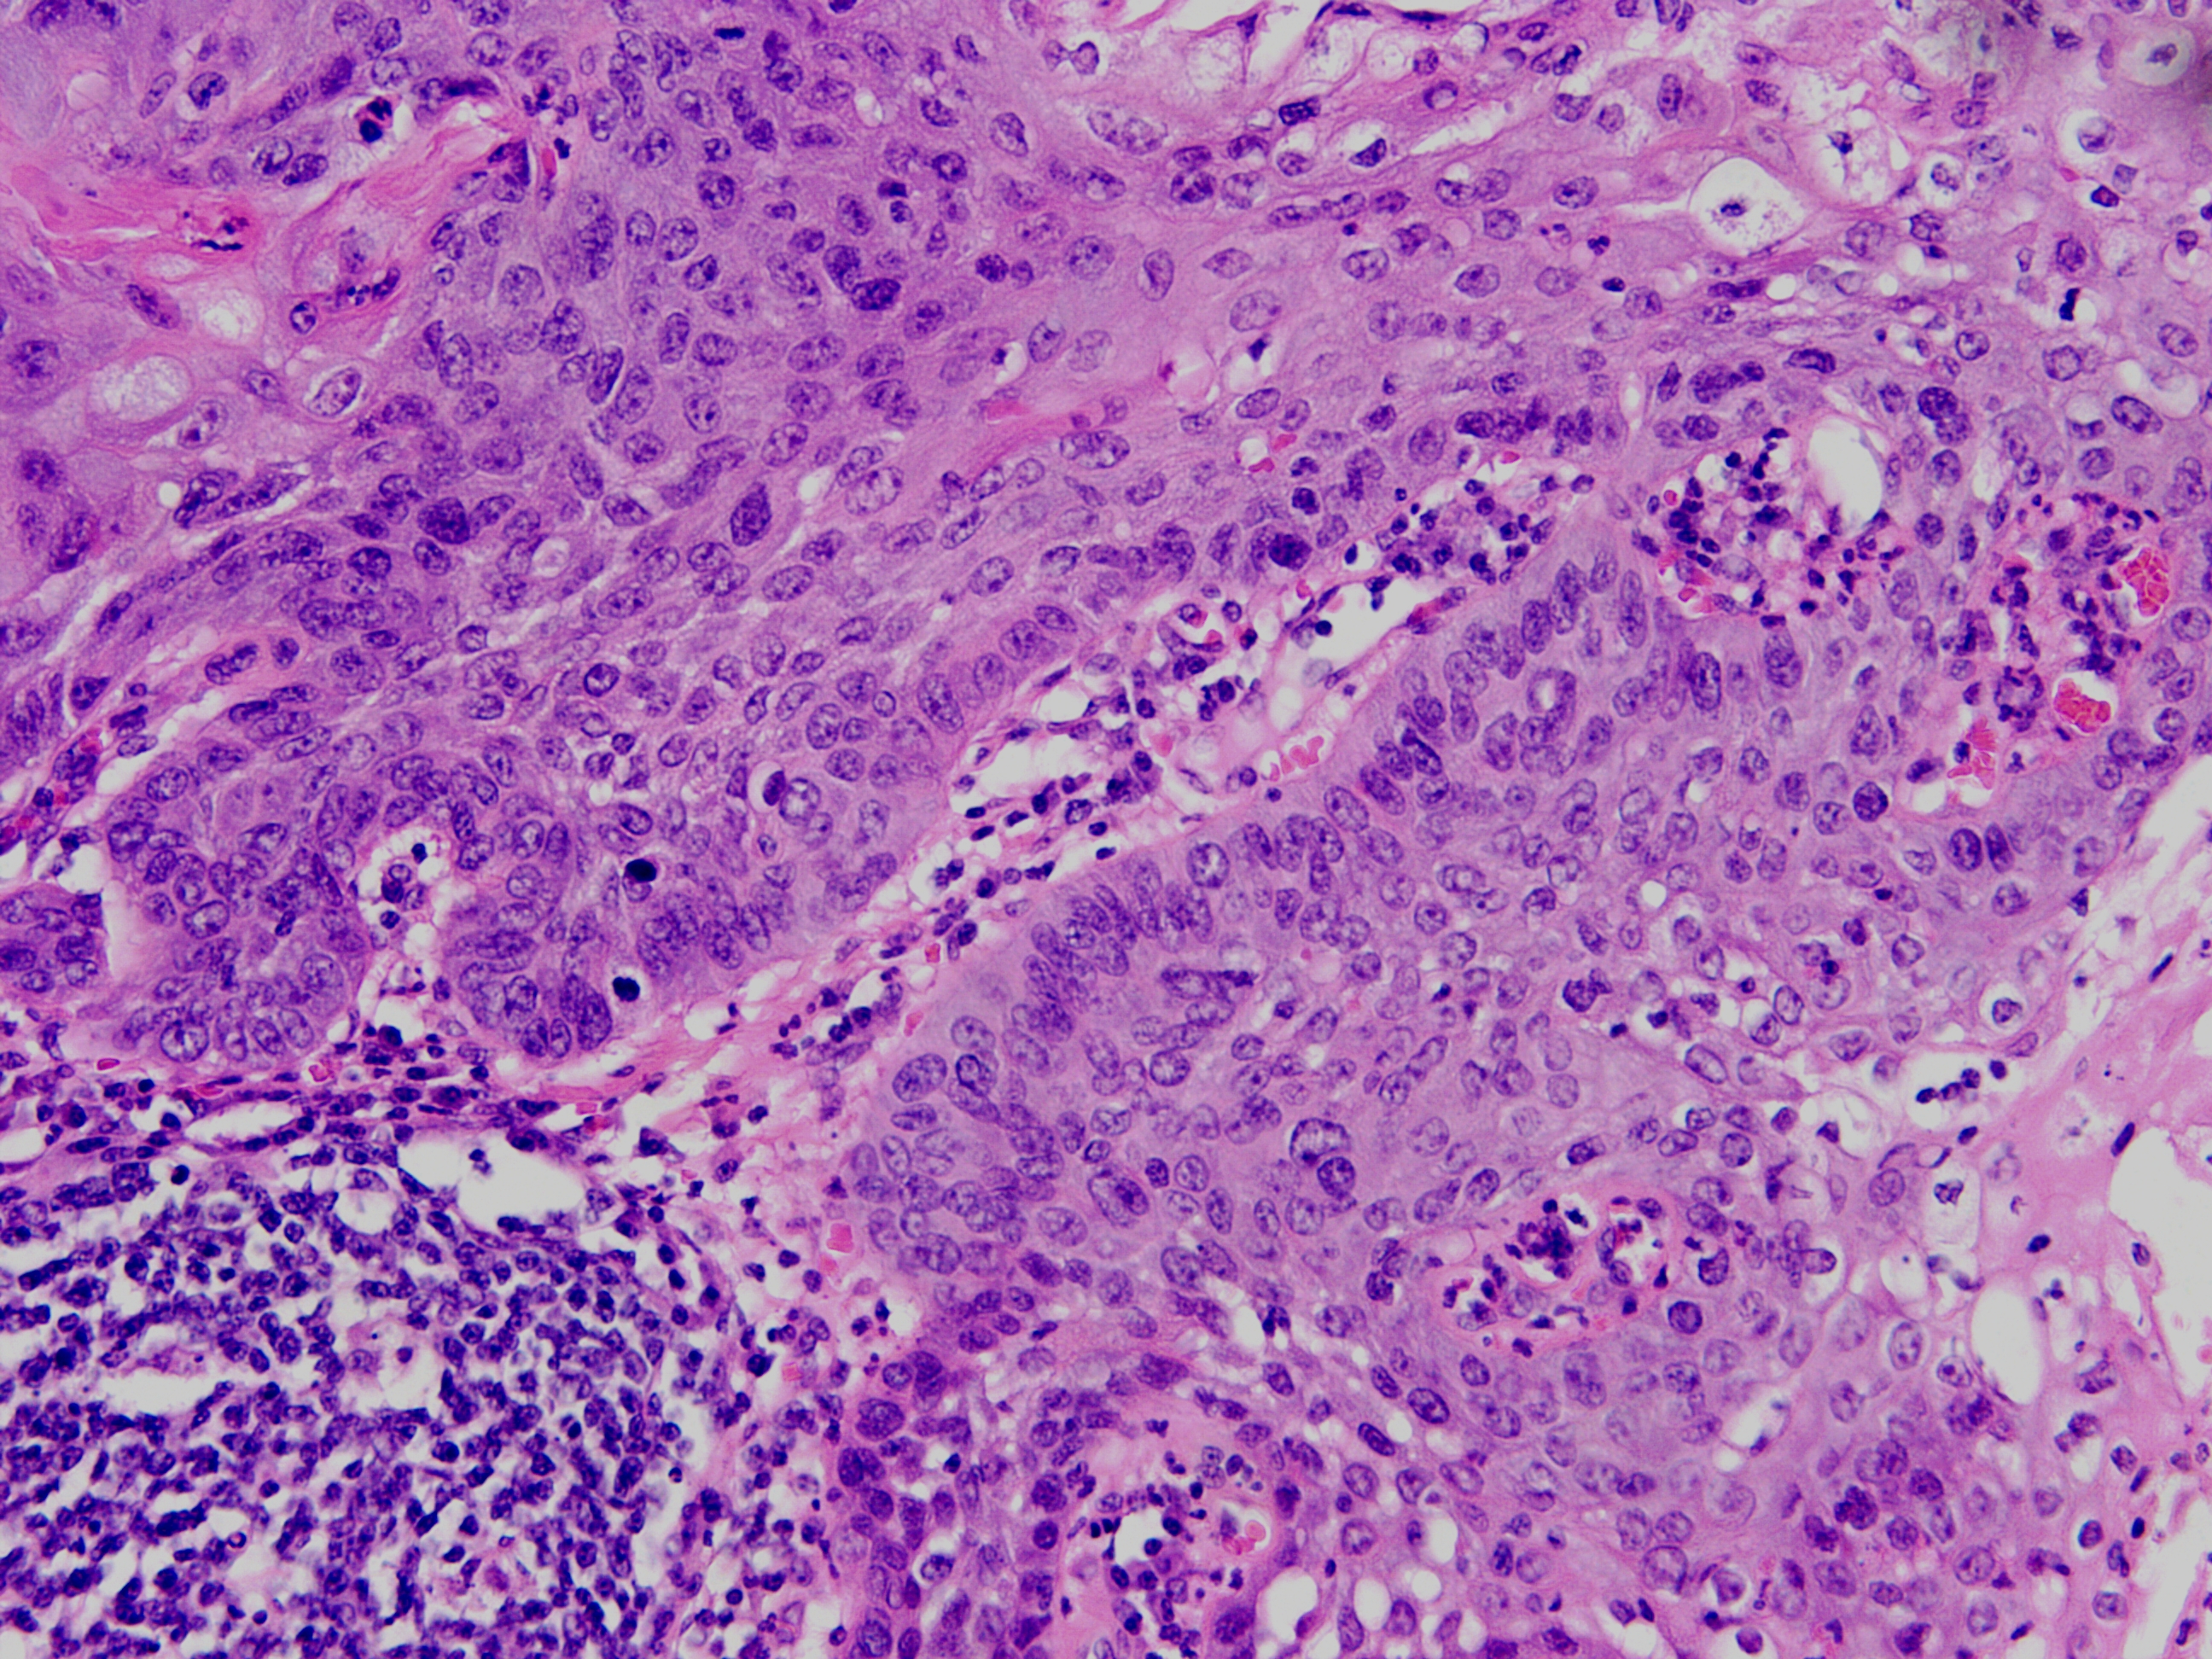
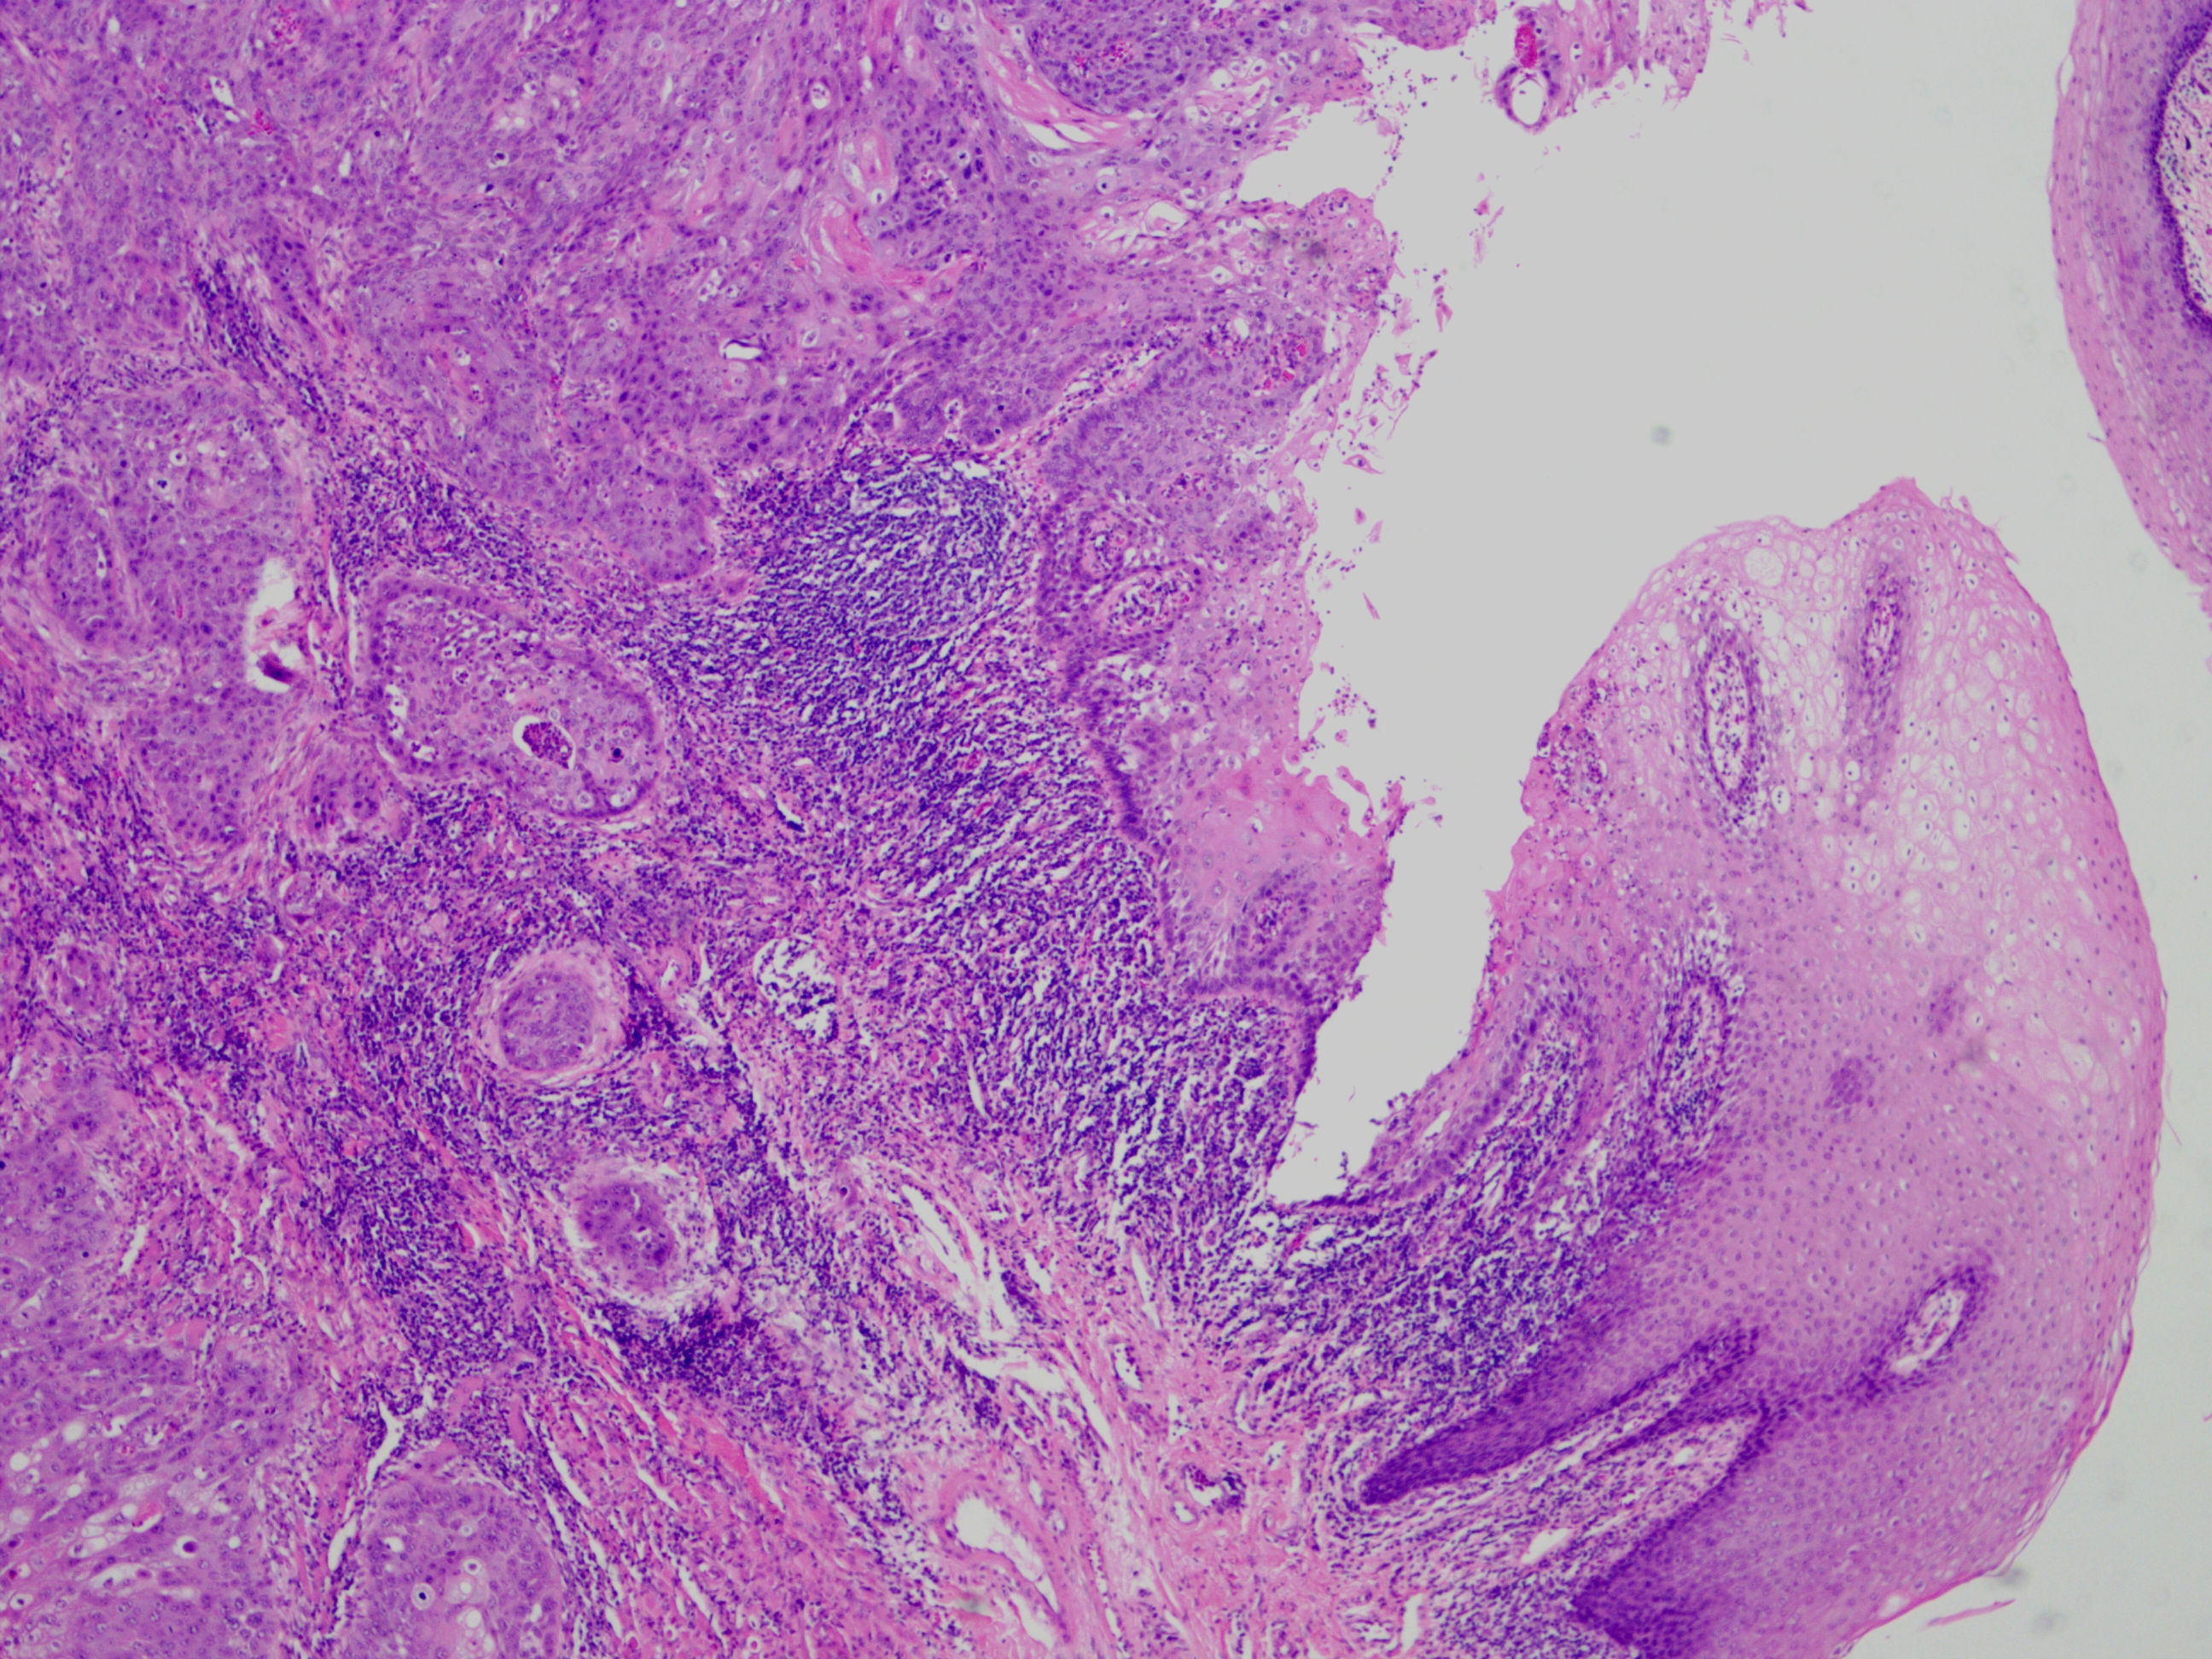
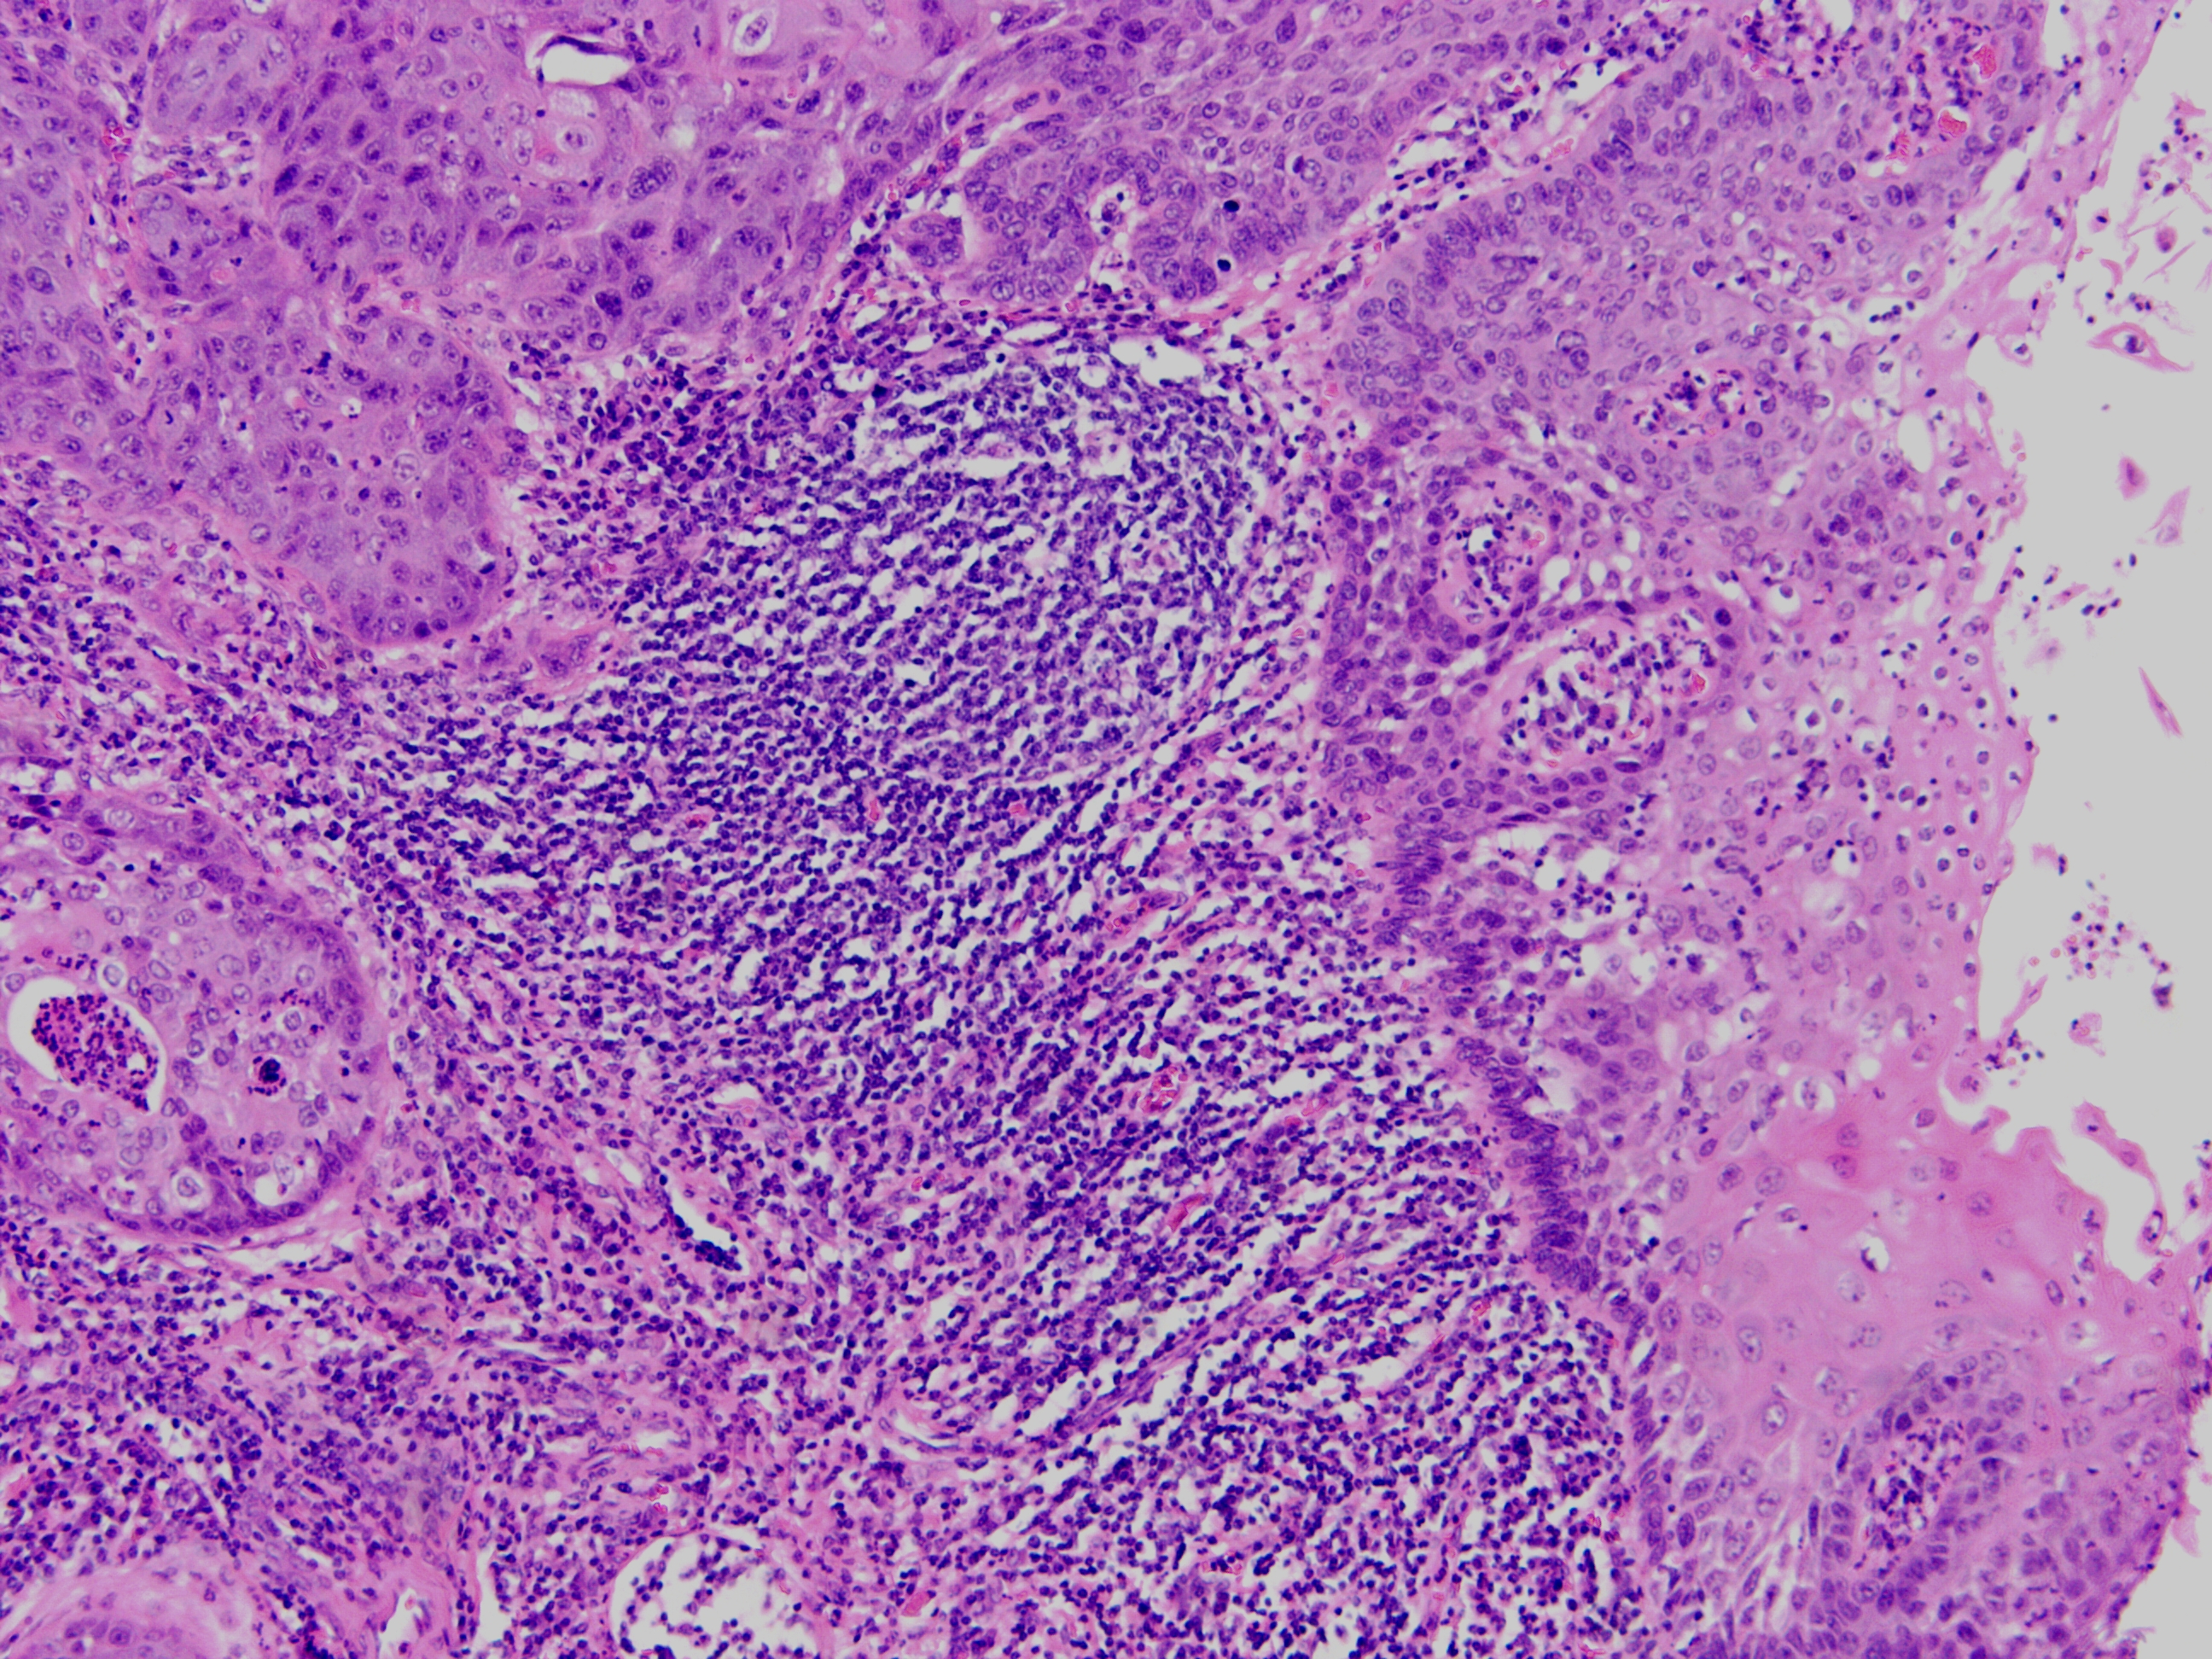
Light microscopy, hematoxylin and eosin stain, tissue from the tongue. In view is the tumor with objectives of 20×, 4× and 10×, in that order.
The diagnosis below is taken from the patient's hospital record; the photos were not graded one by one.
The diagnosis is moderately differentiated squamous cell carcinoma of the tongue.